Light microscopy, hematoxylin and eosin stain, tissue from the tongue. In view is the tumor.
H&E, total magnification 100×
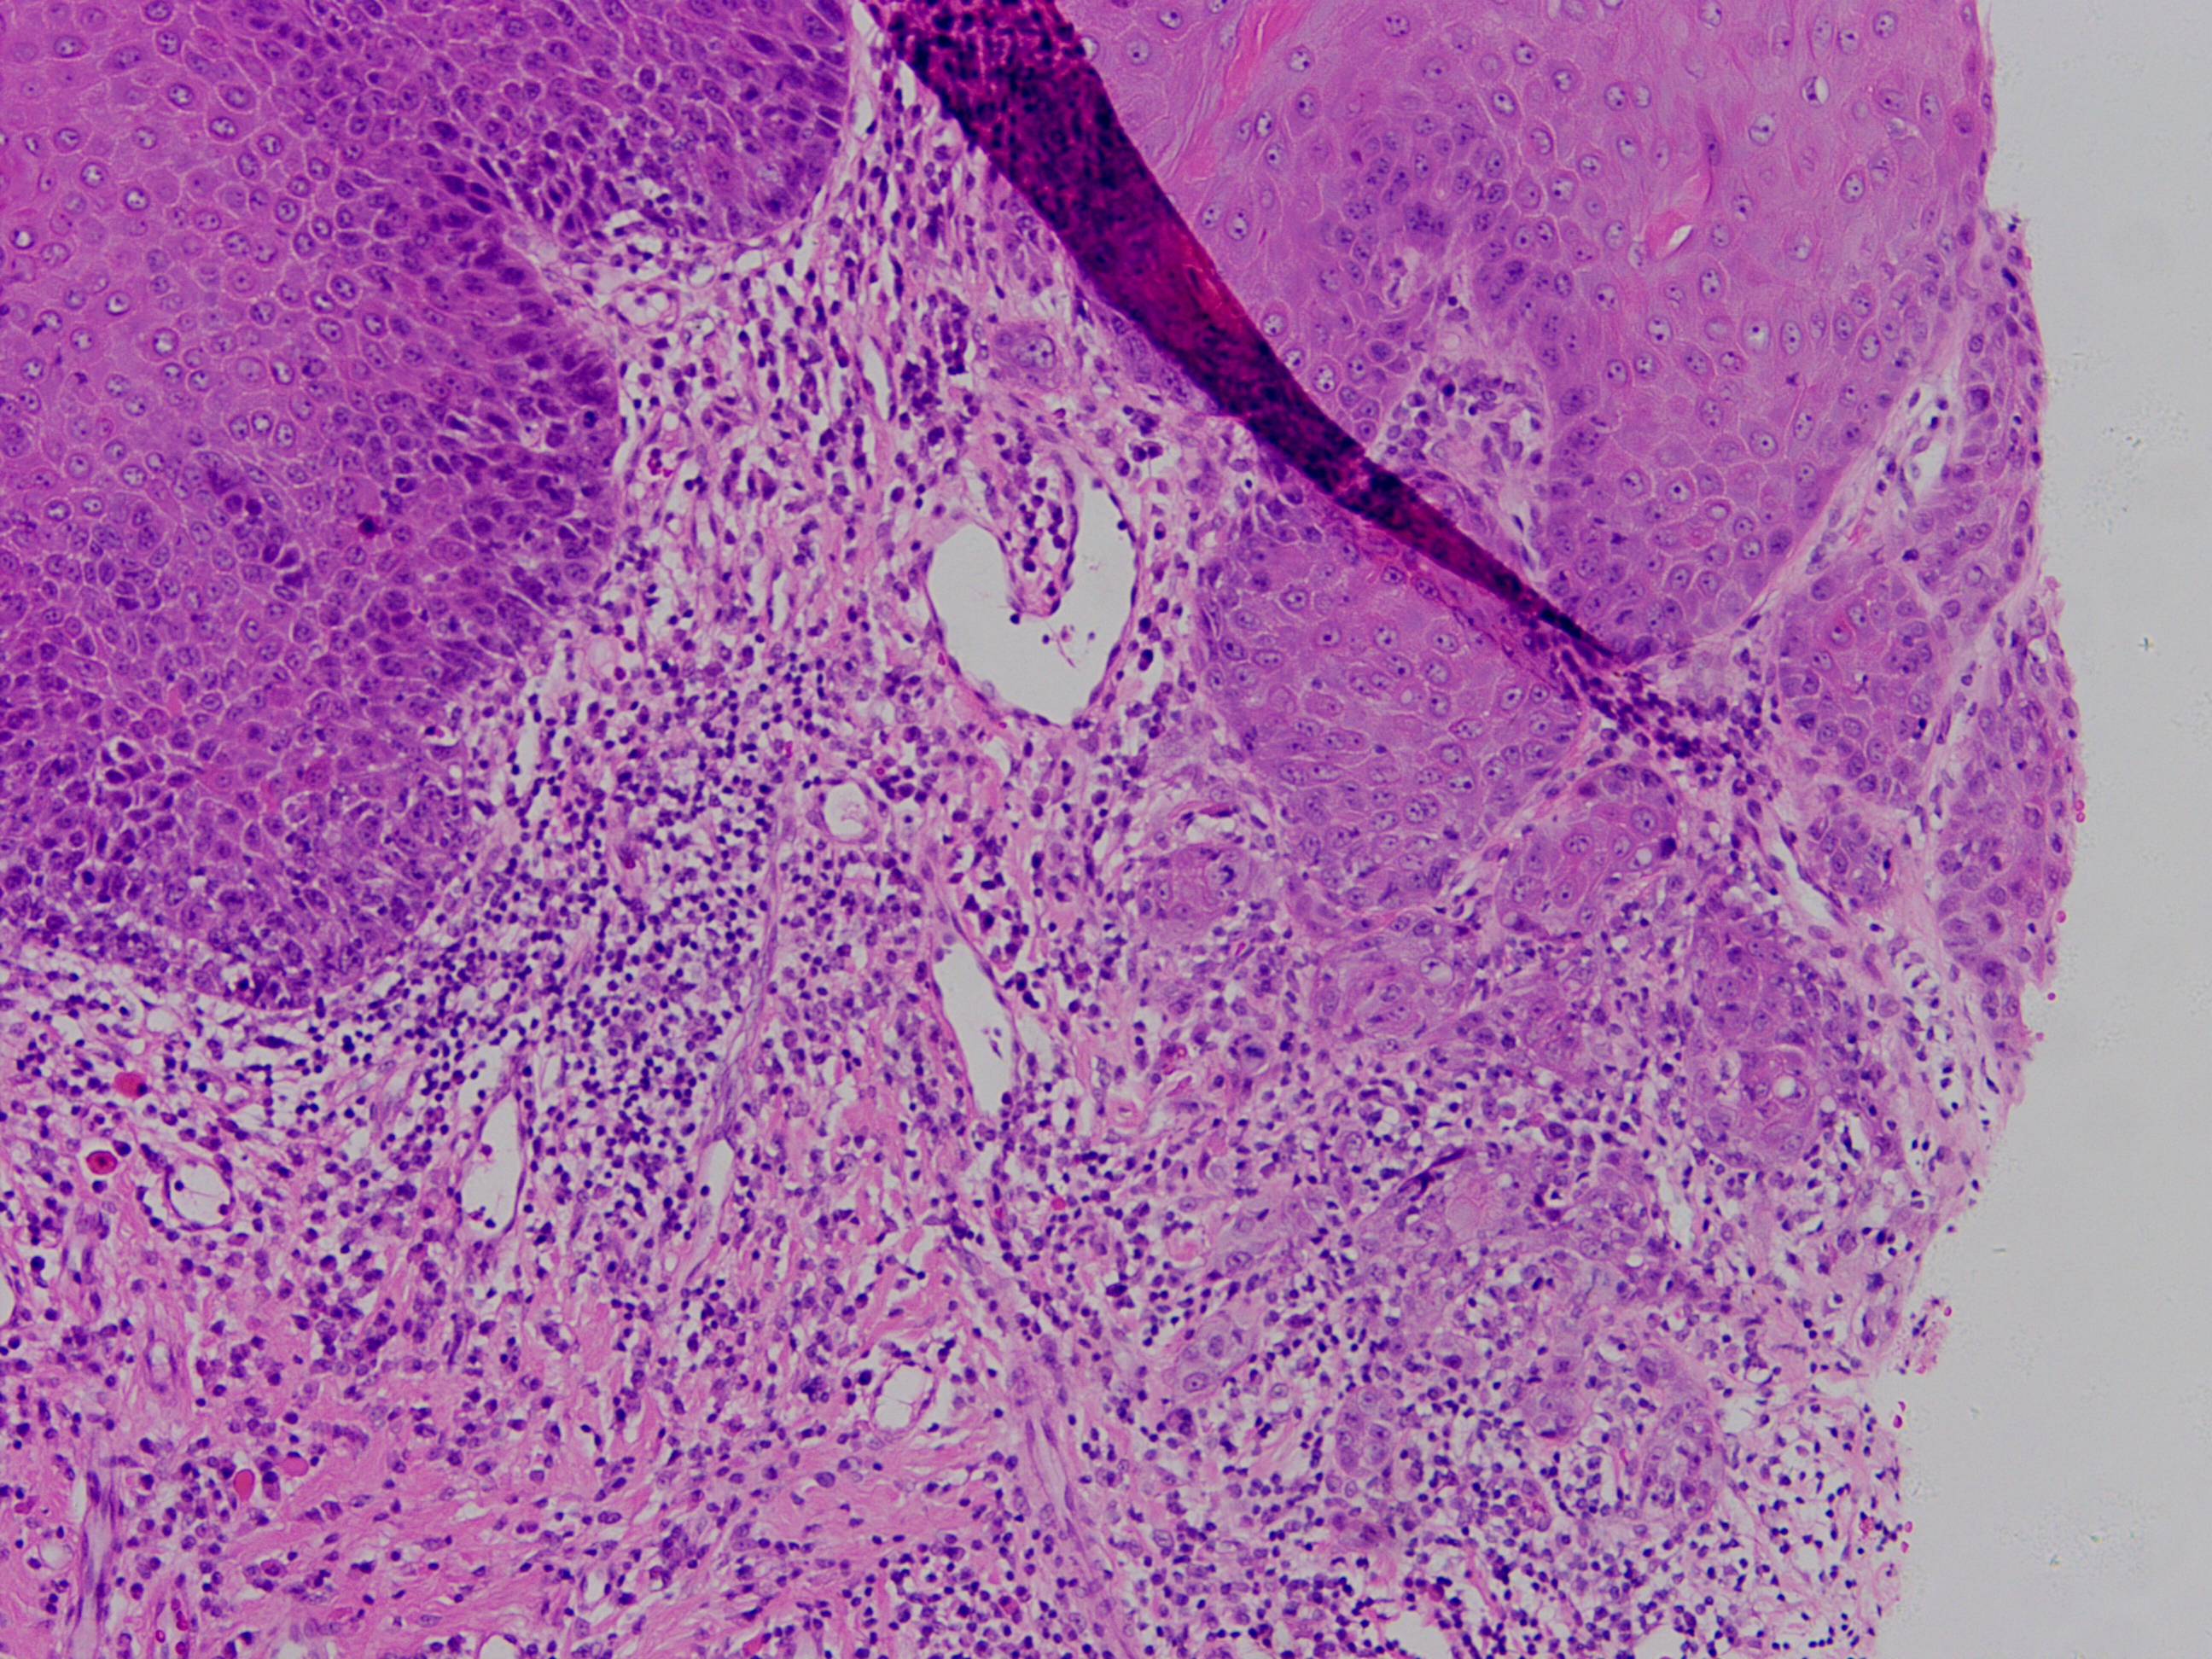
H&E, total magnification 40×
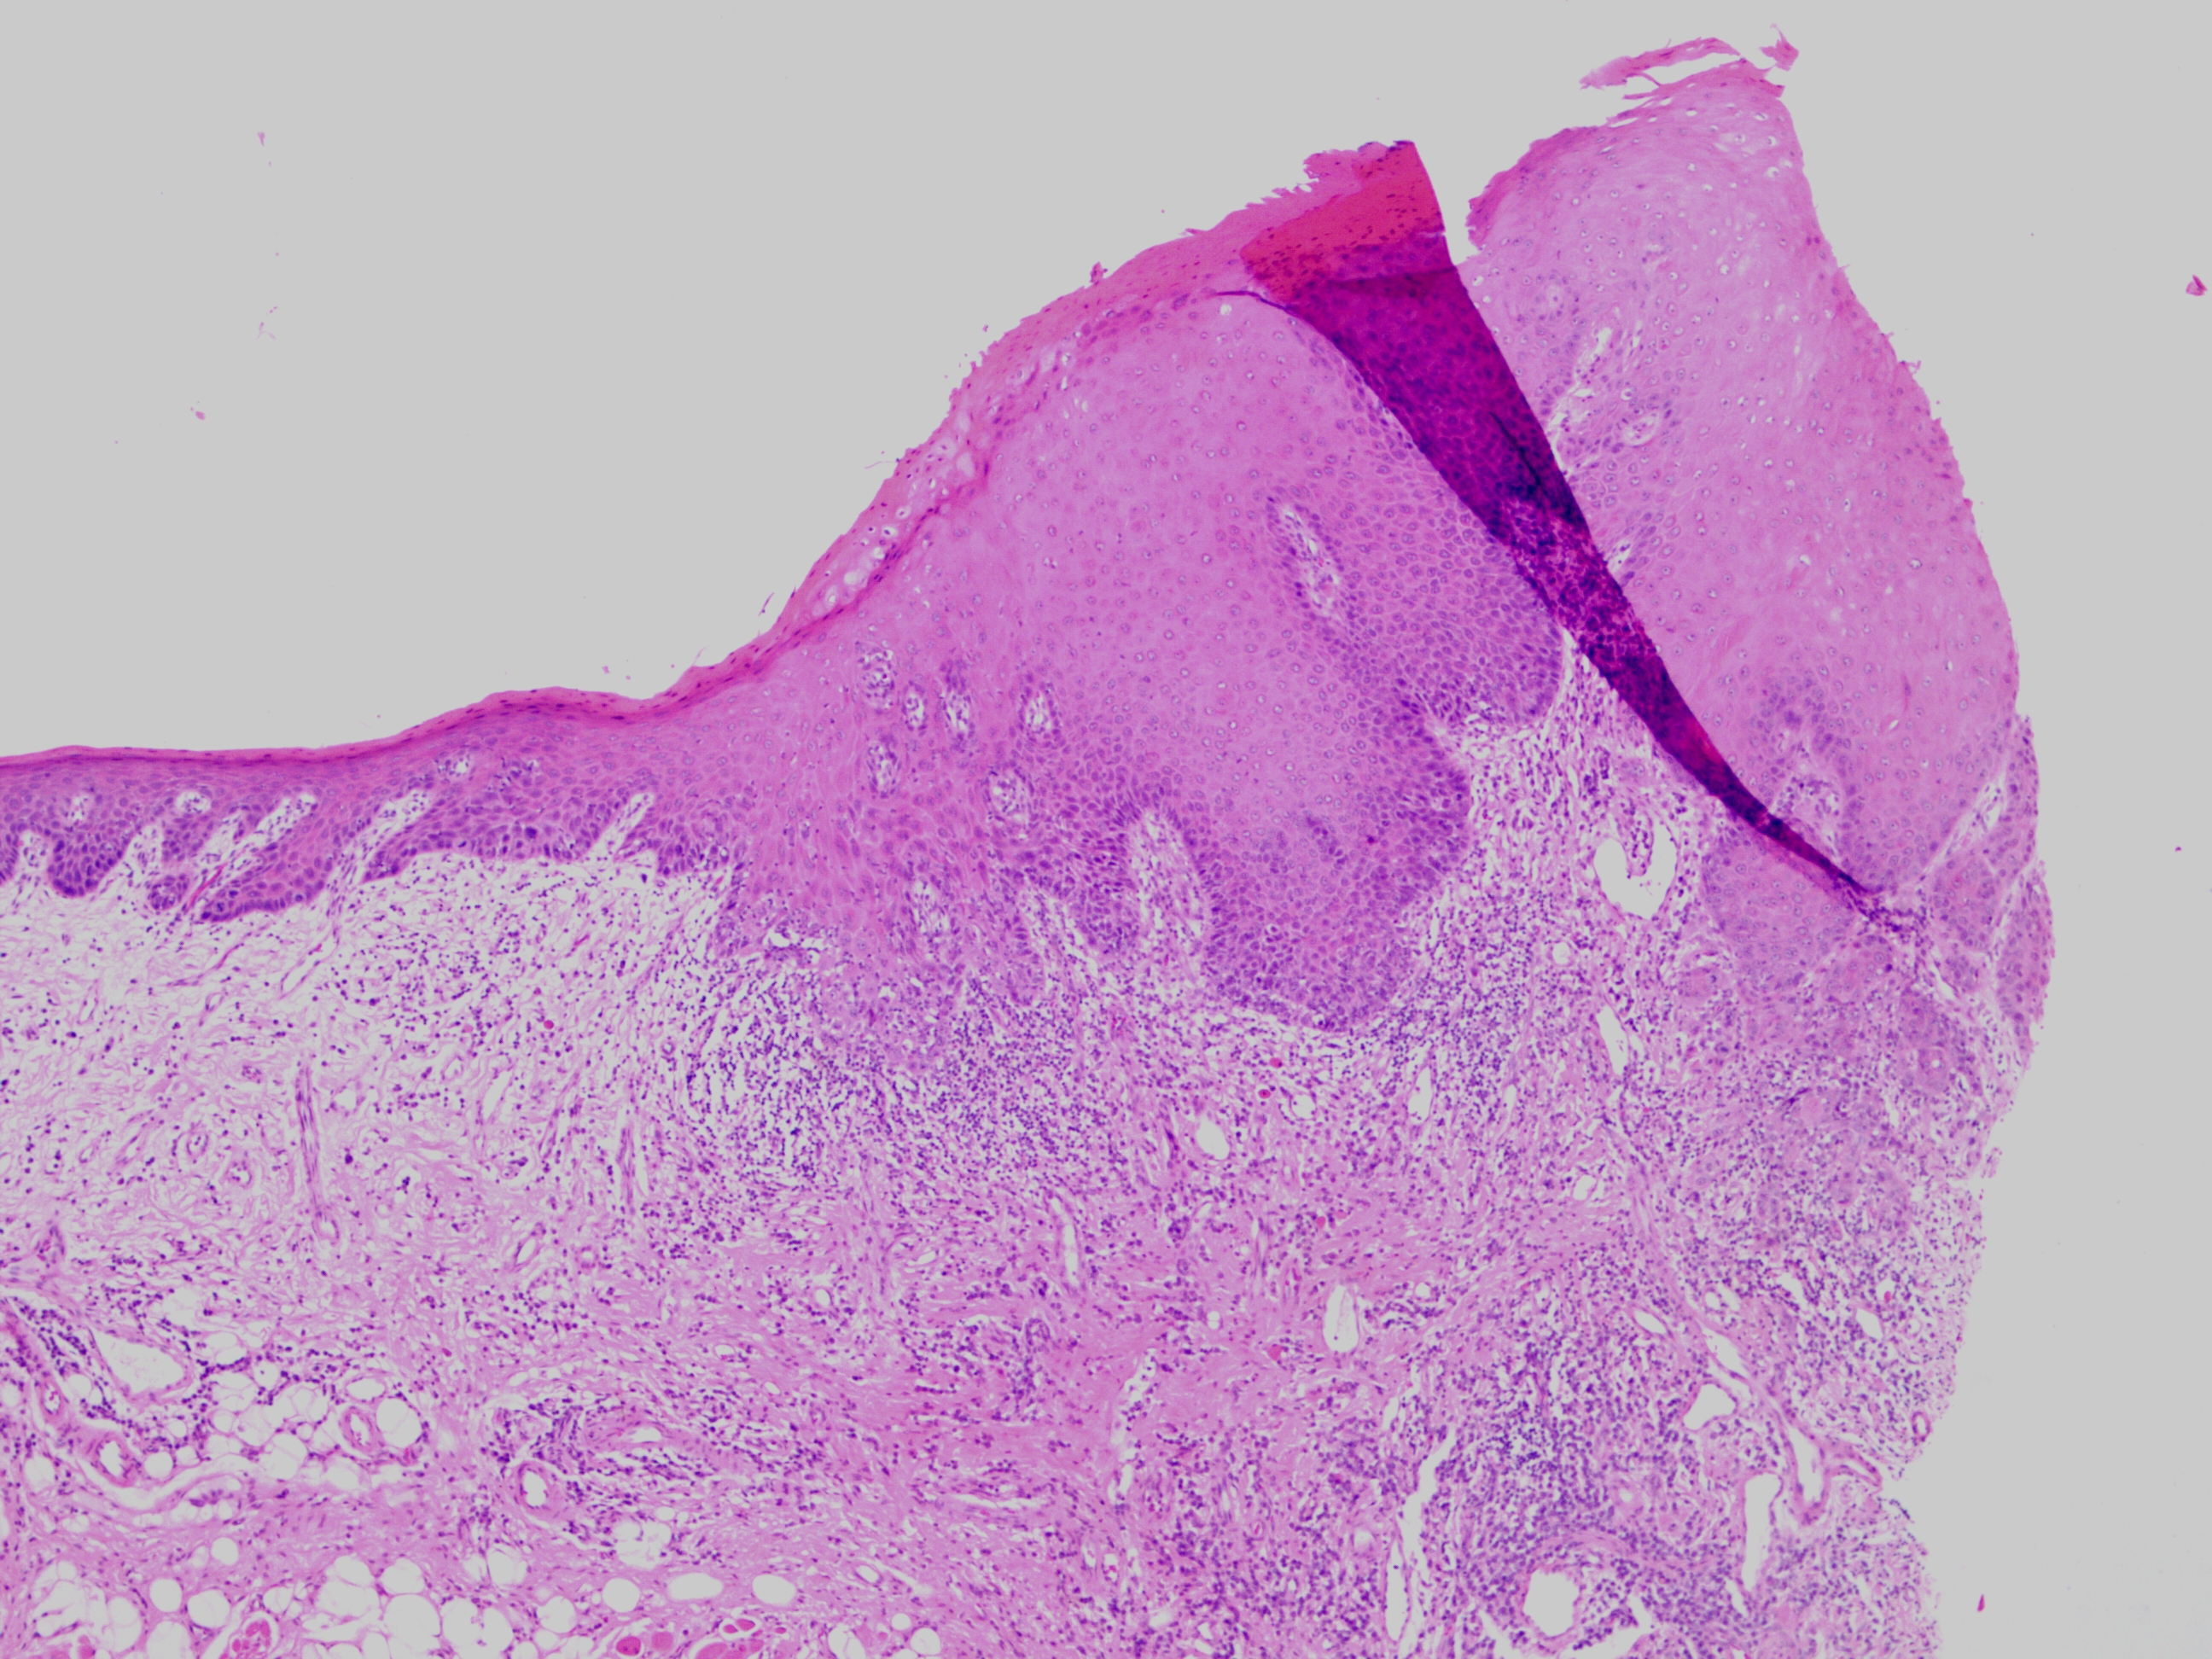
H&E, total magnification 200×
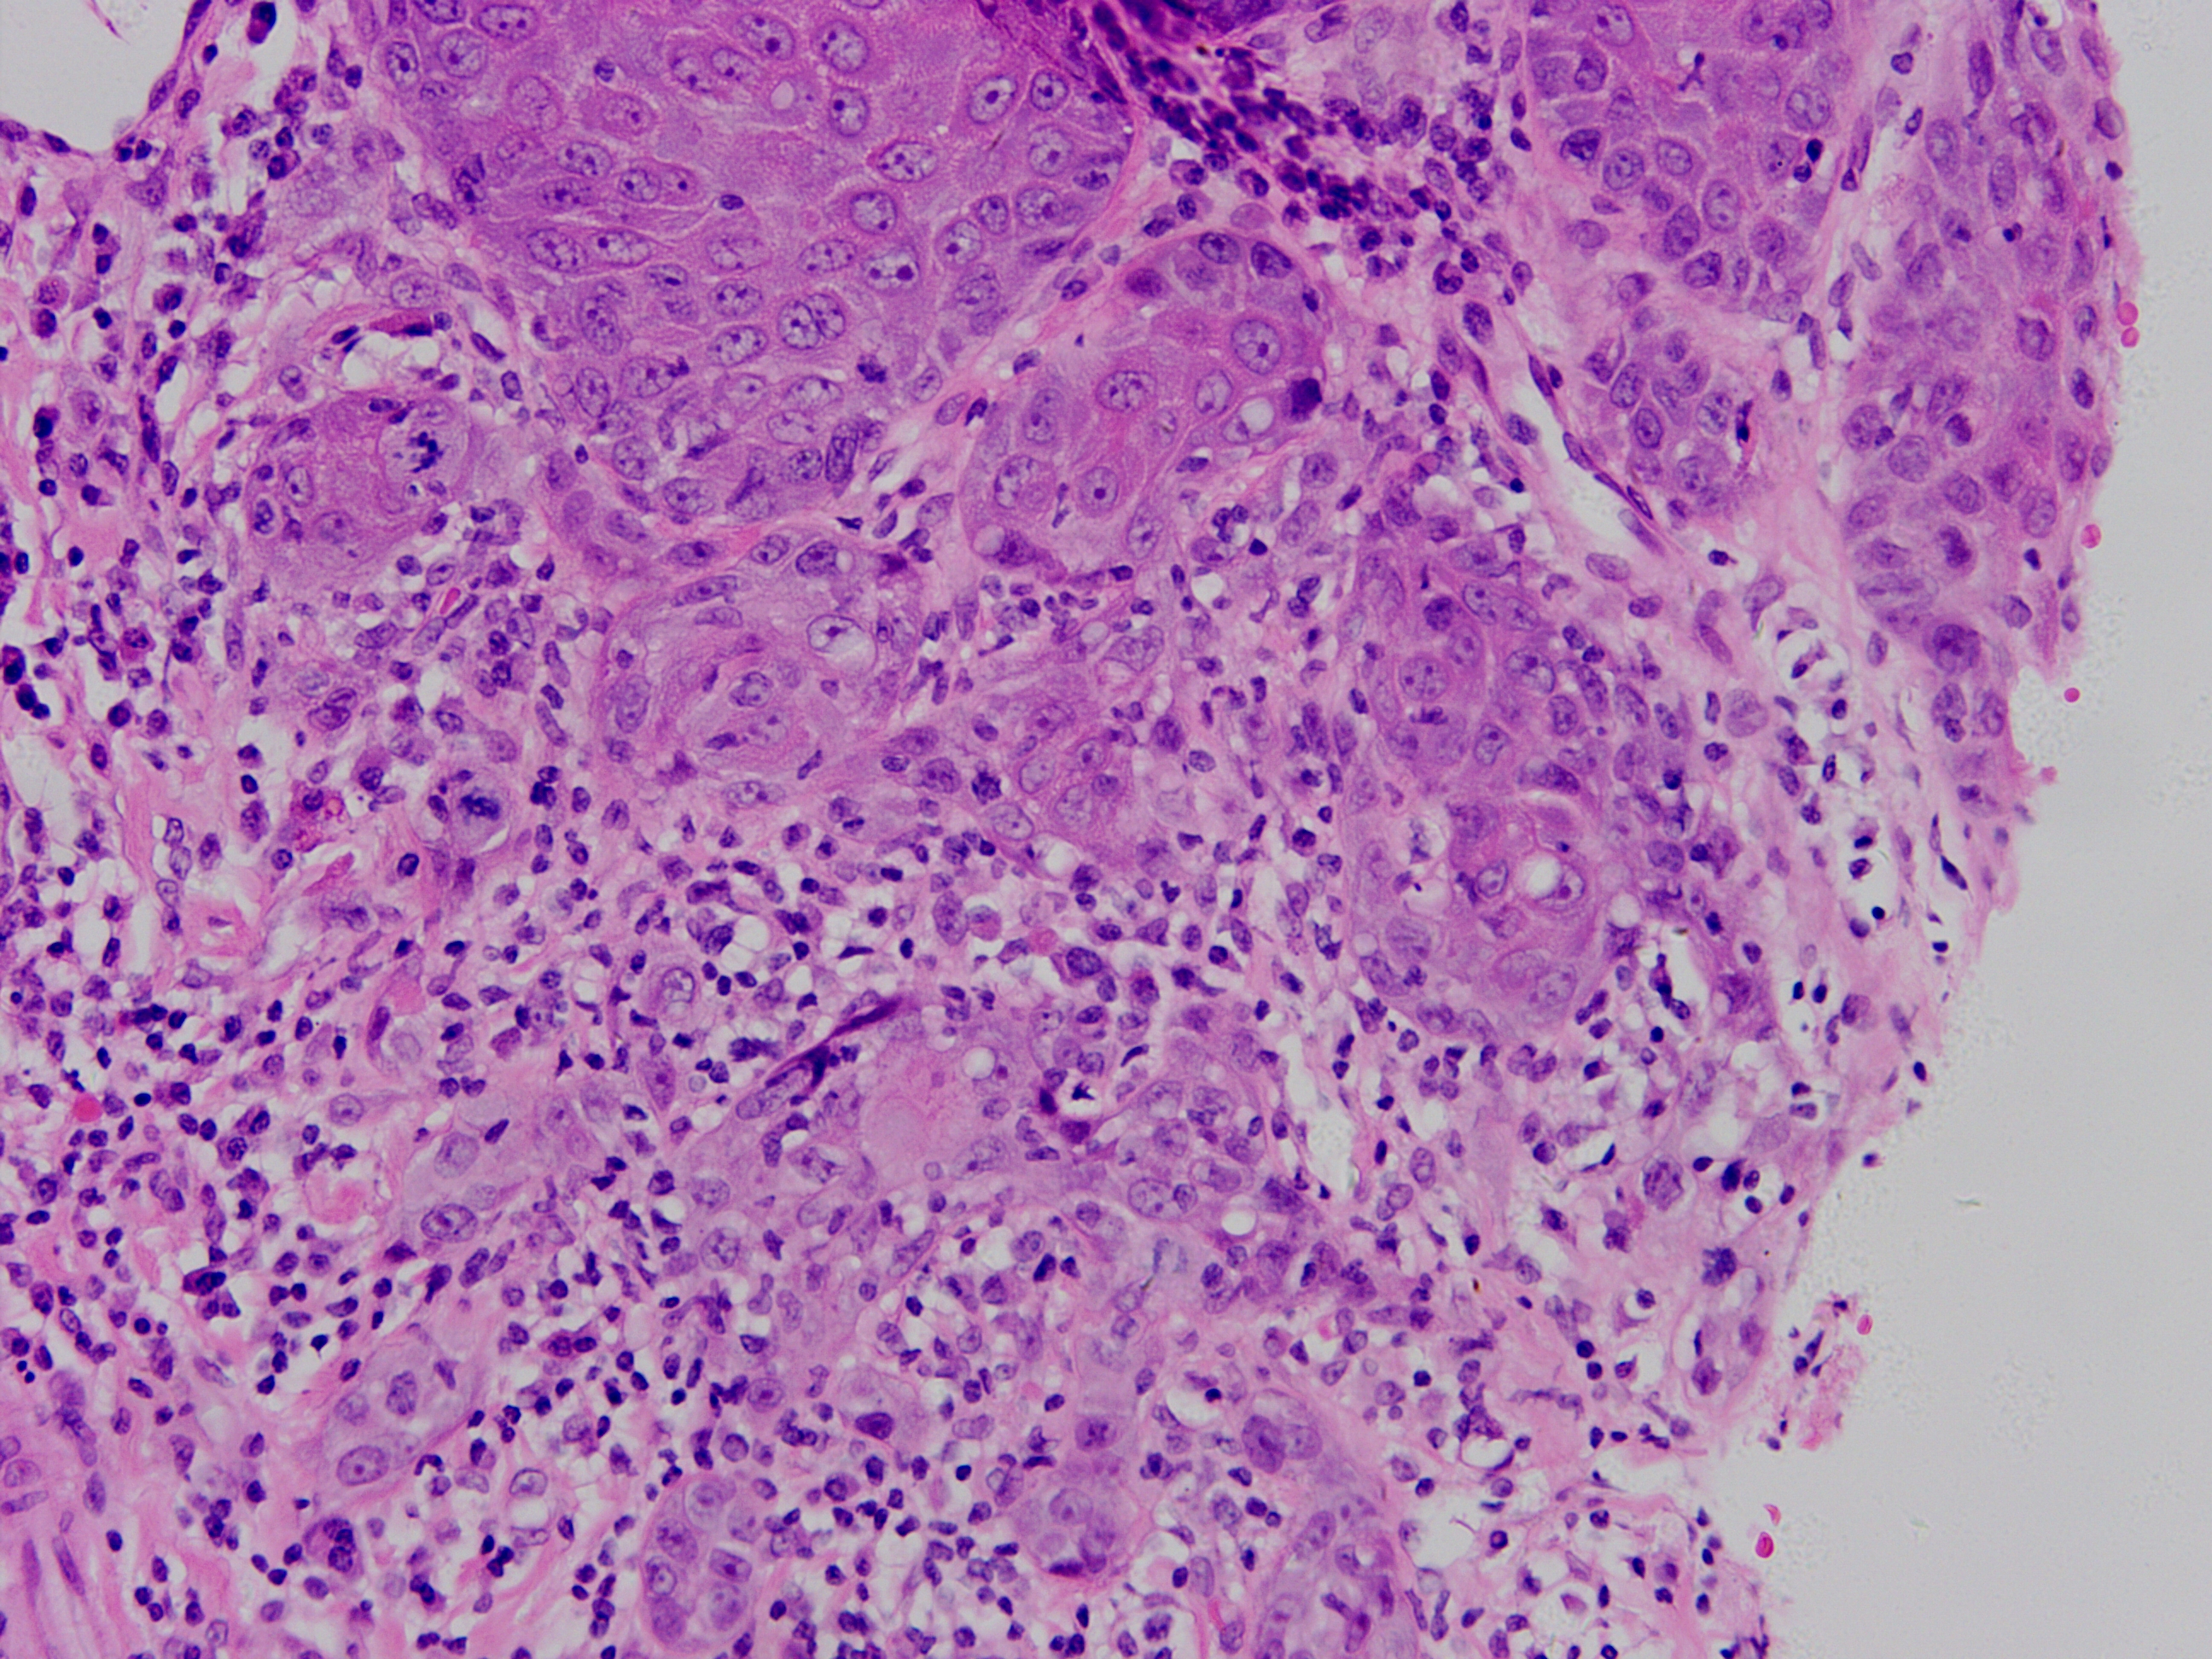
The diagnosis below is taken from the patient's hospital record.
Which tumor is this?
Oral squamous cell carcinoma.